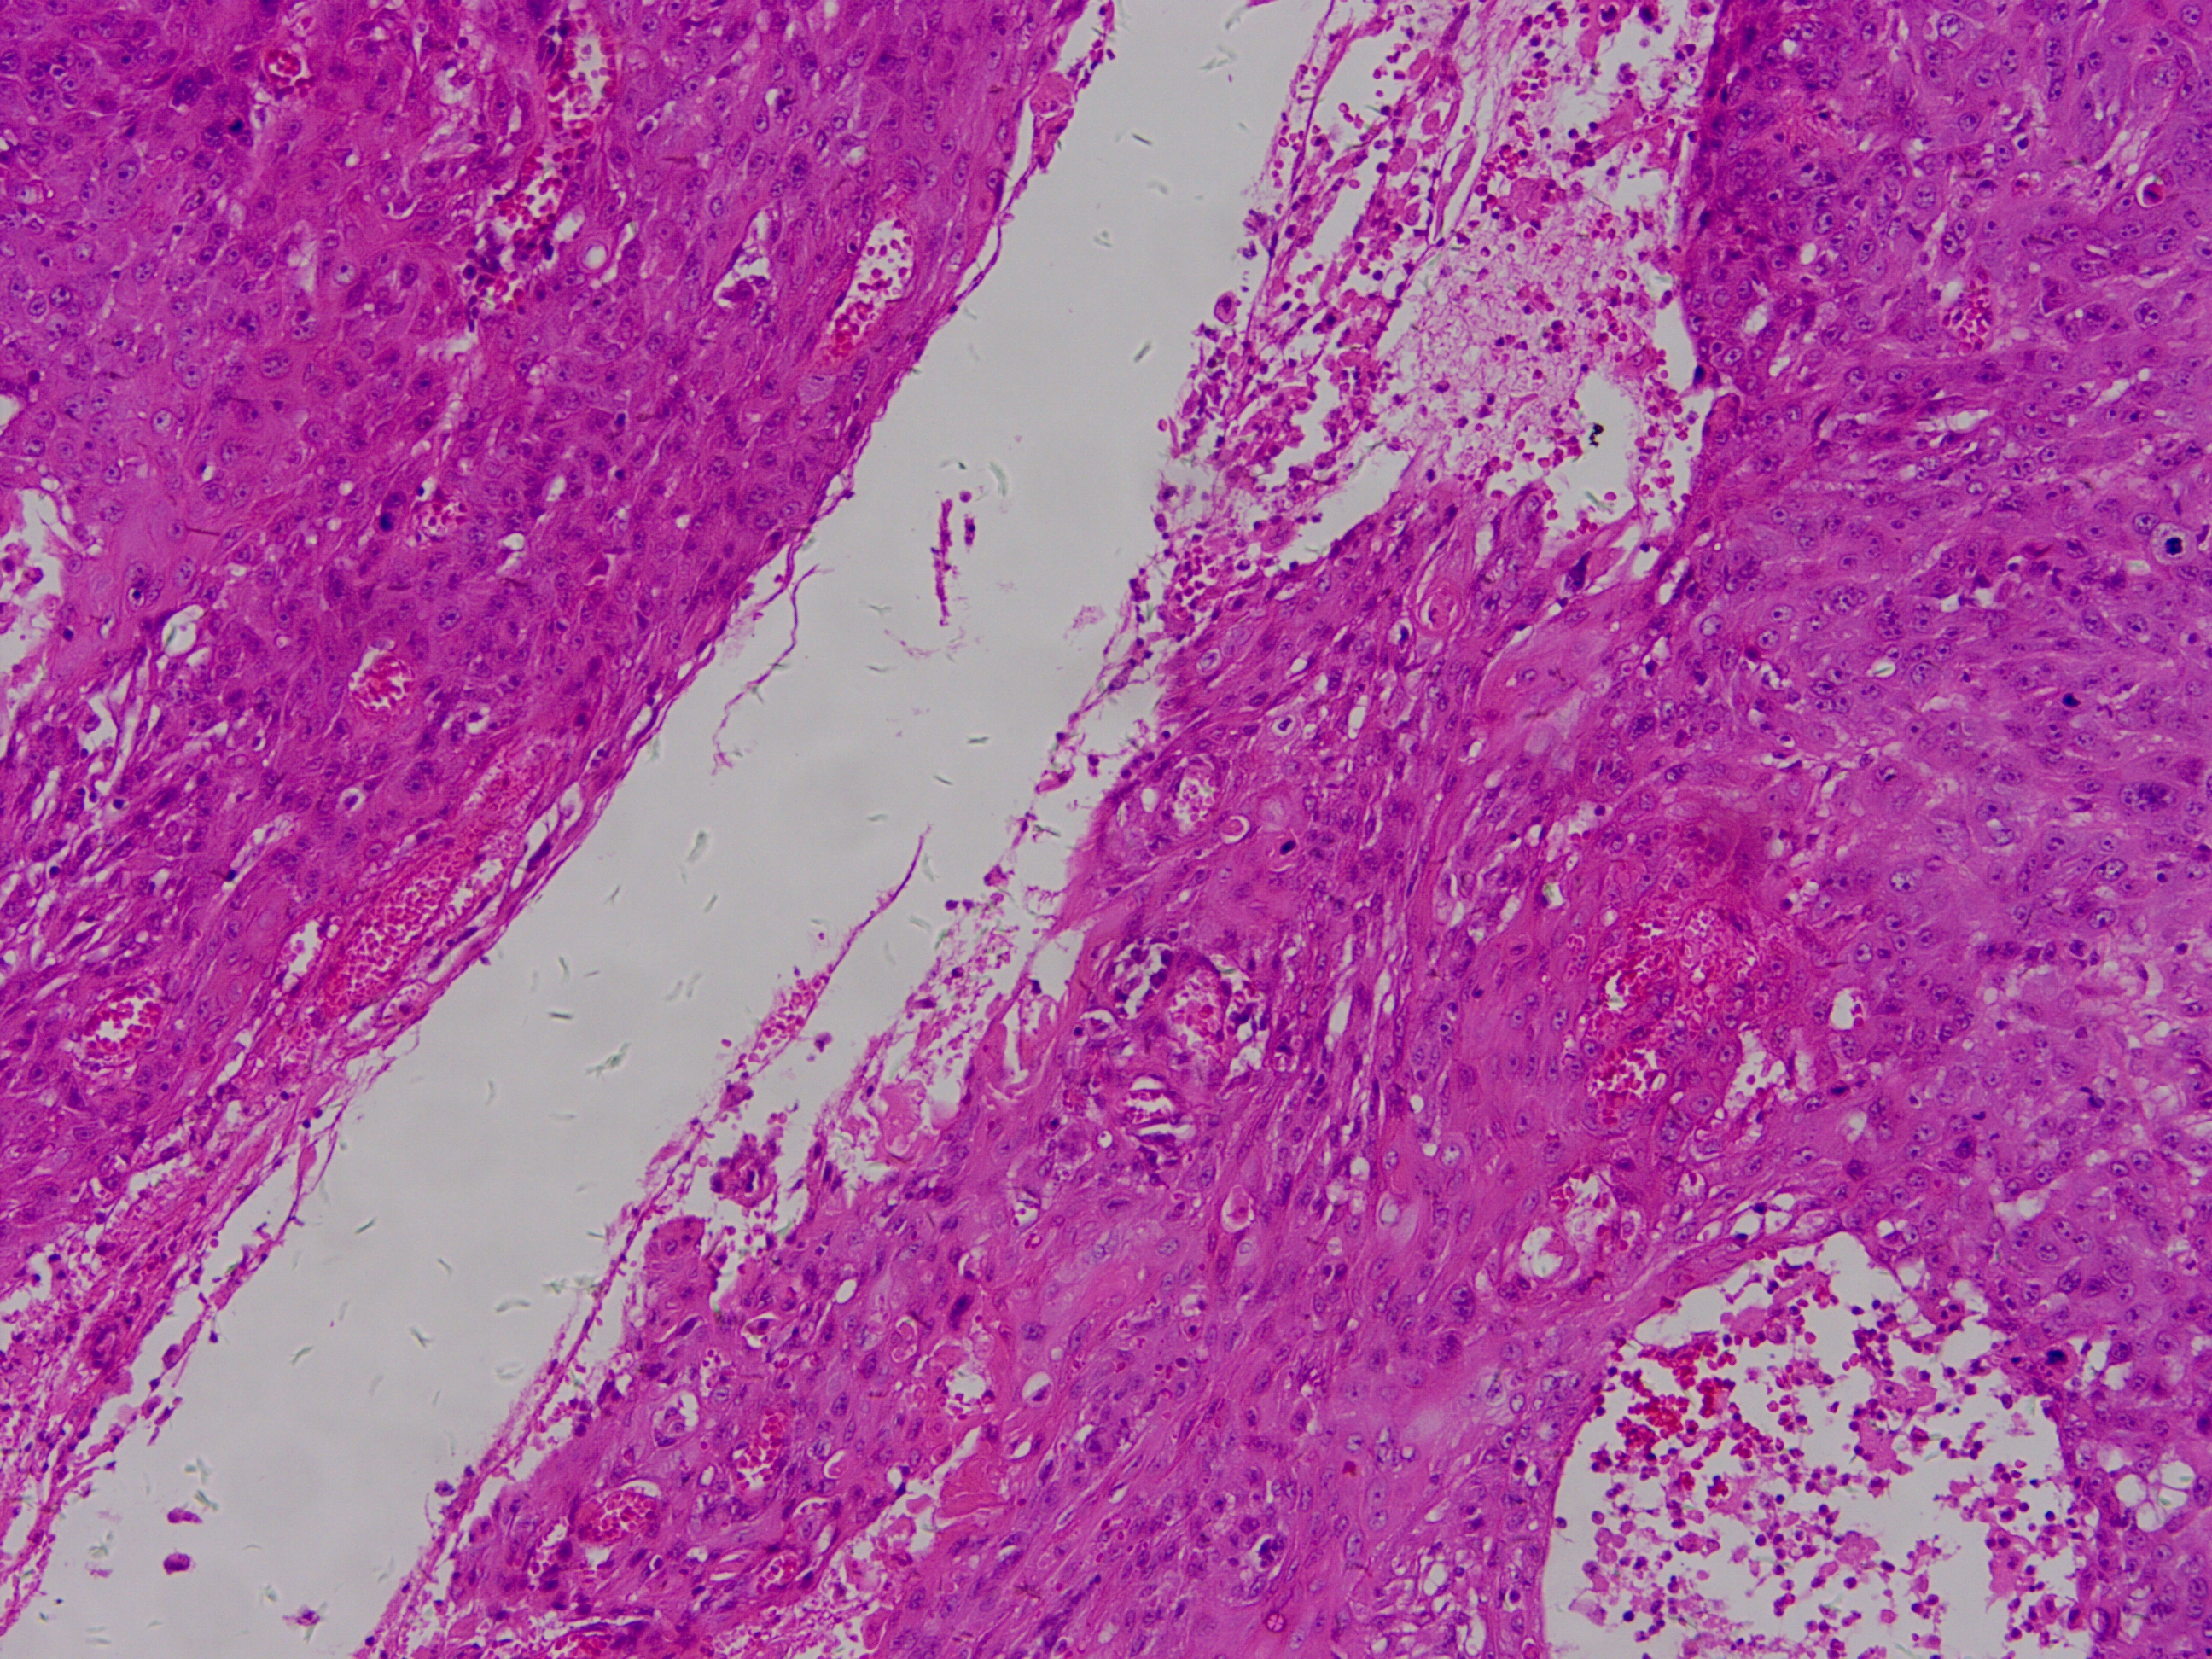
(H&E, original magnification x100)
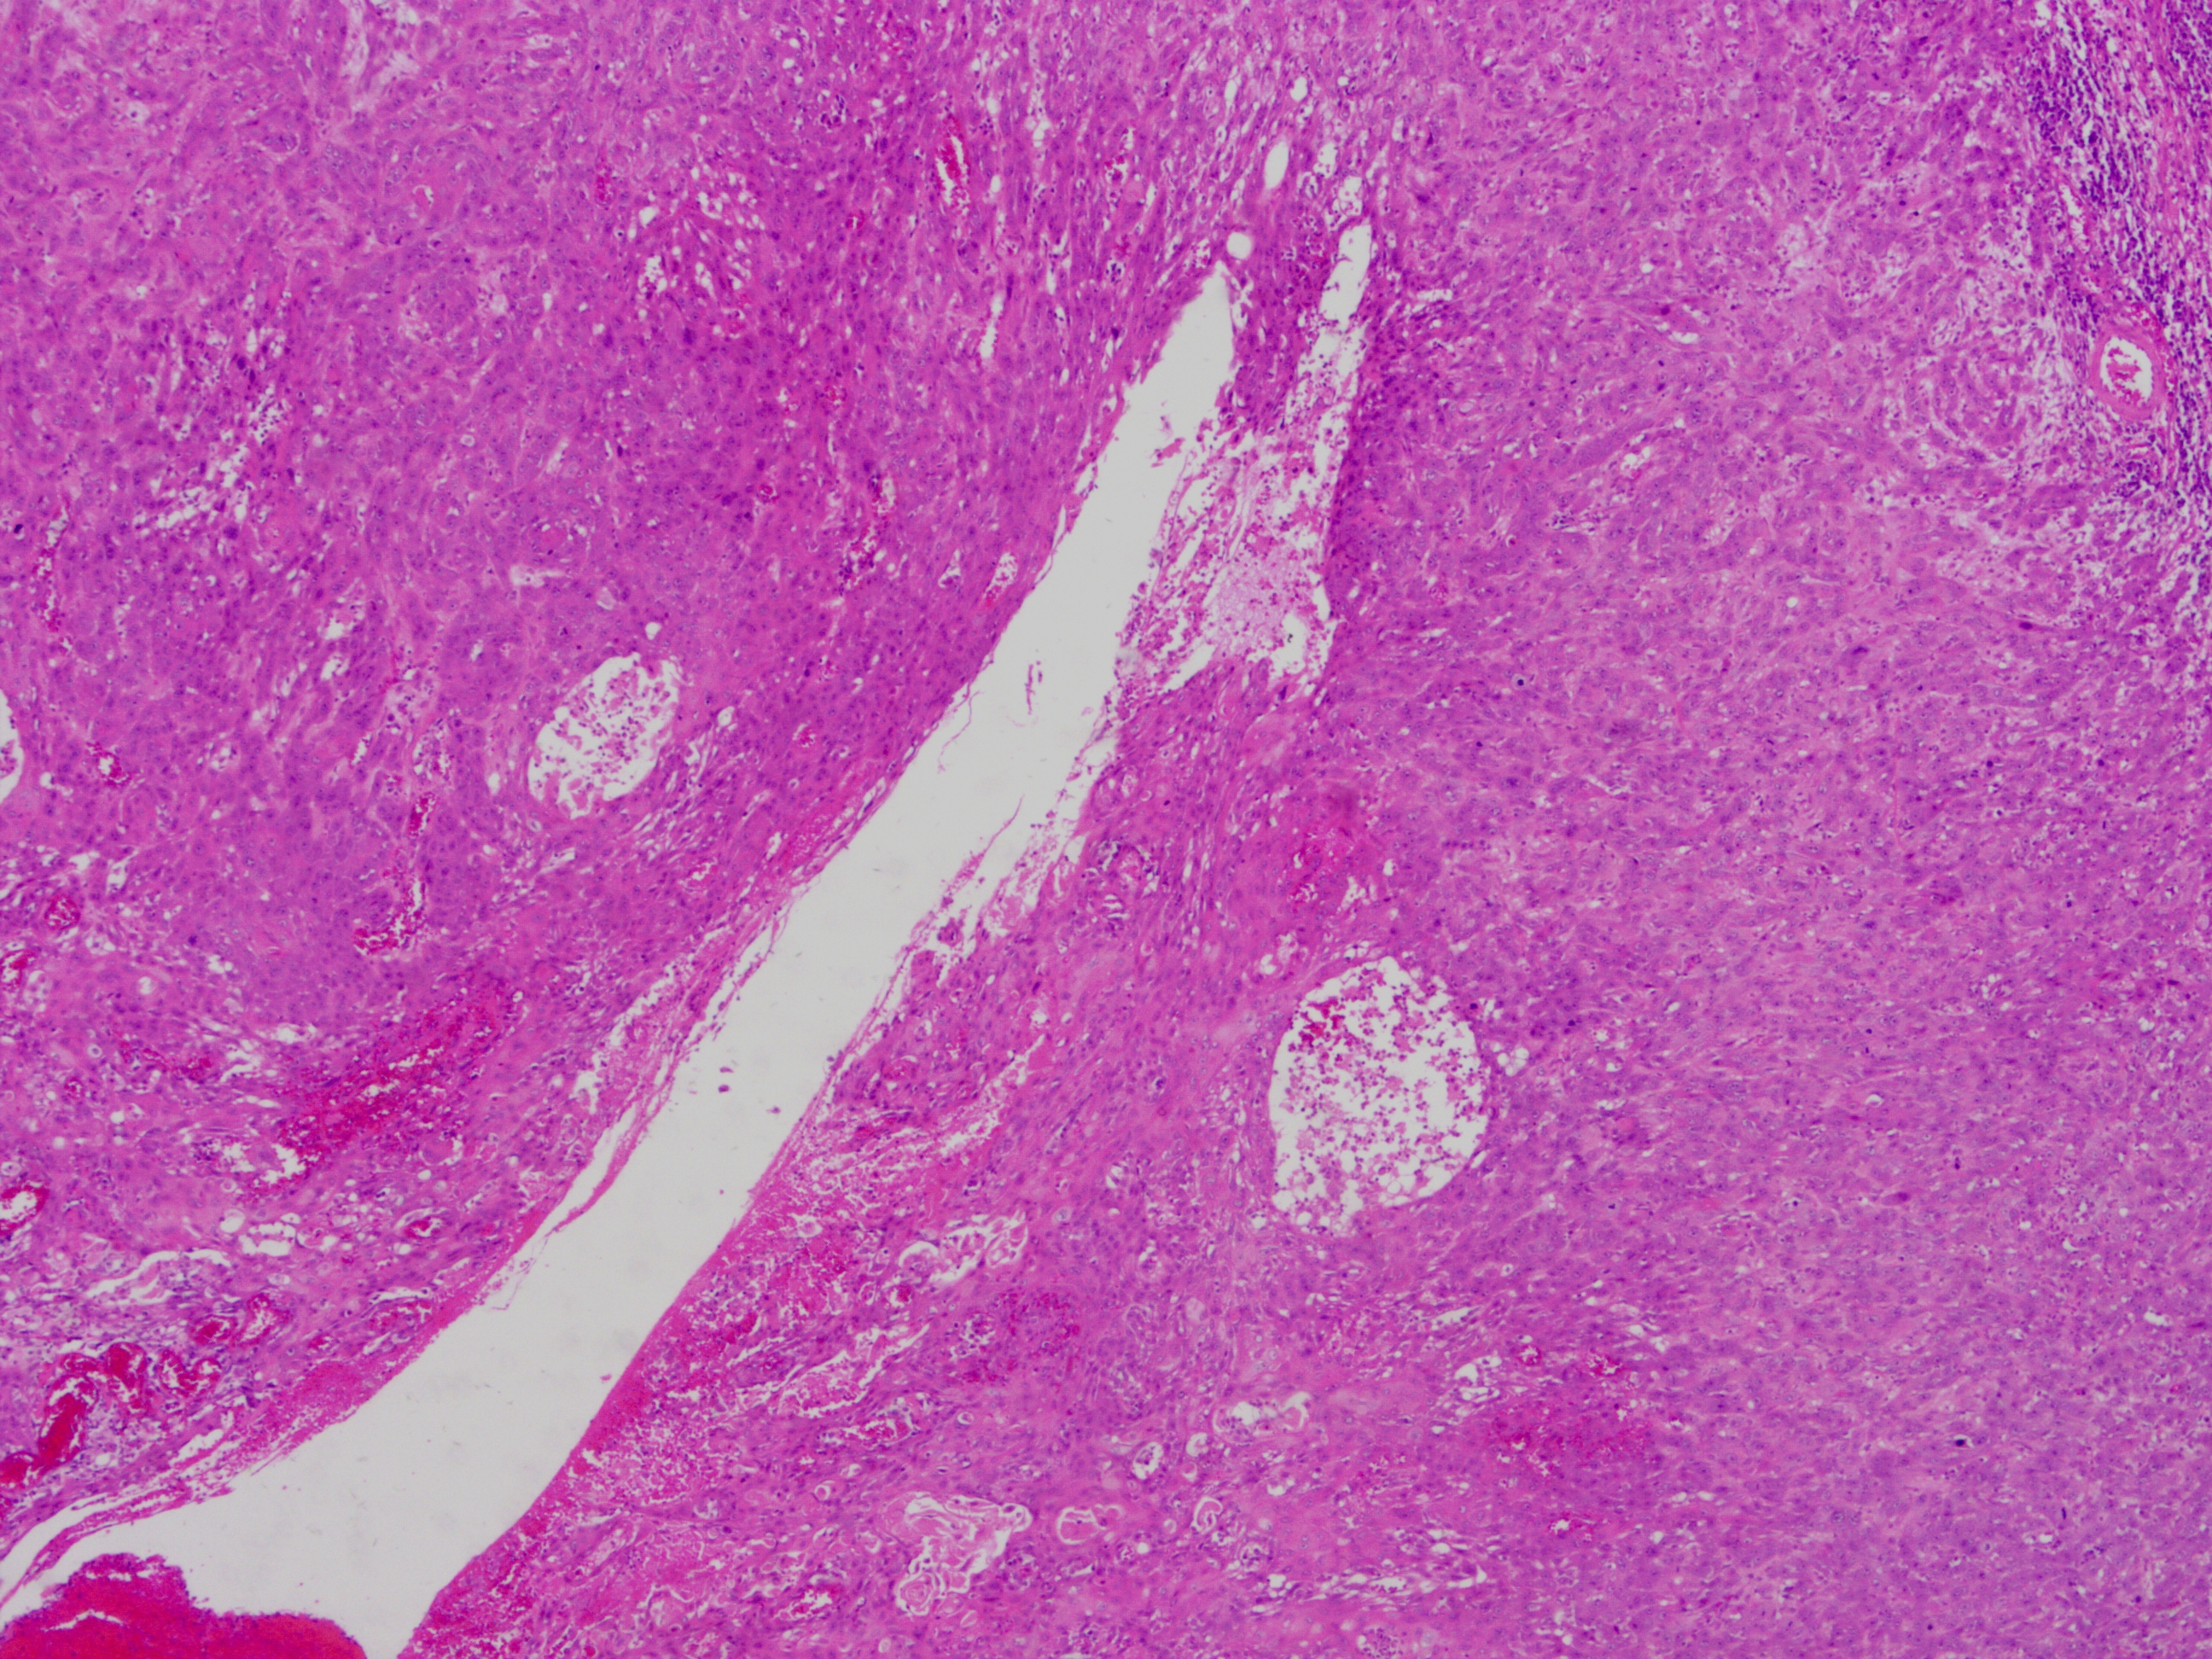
(H&E, original magnification x40)
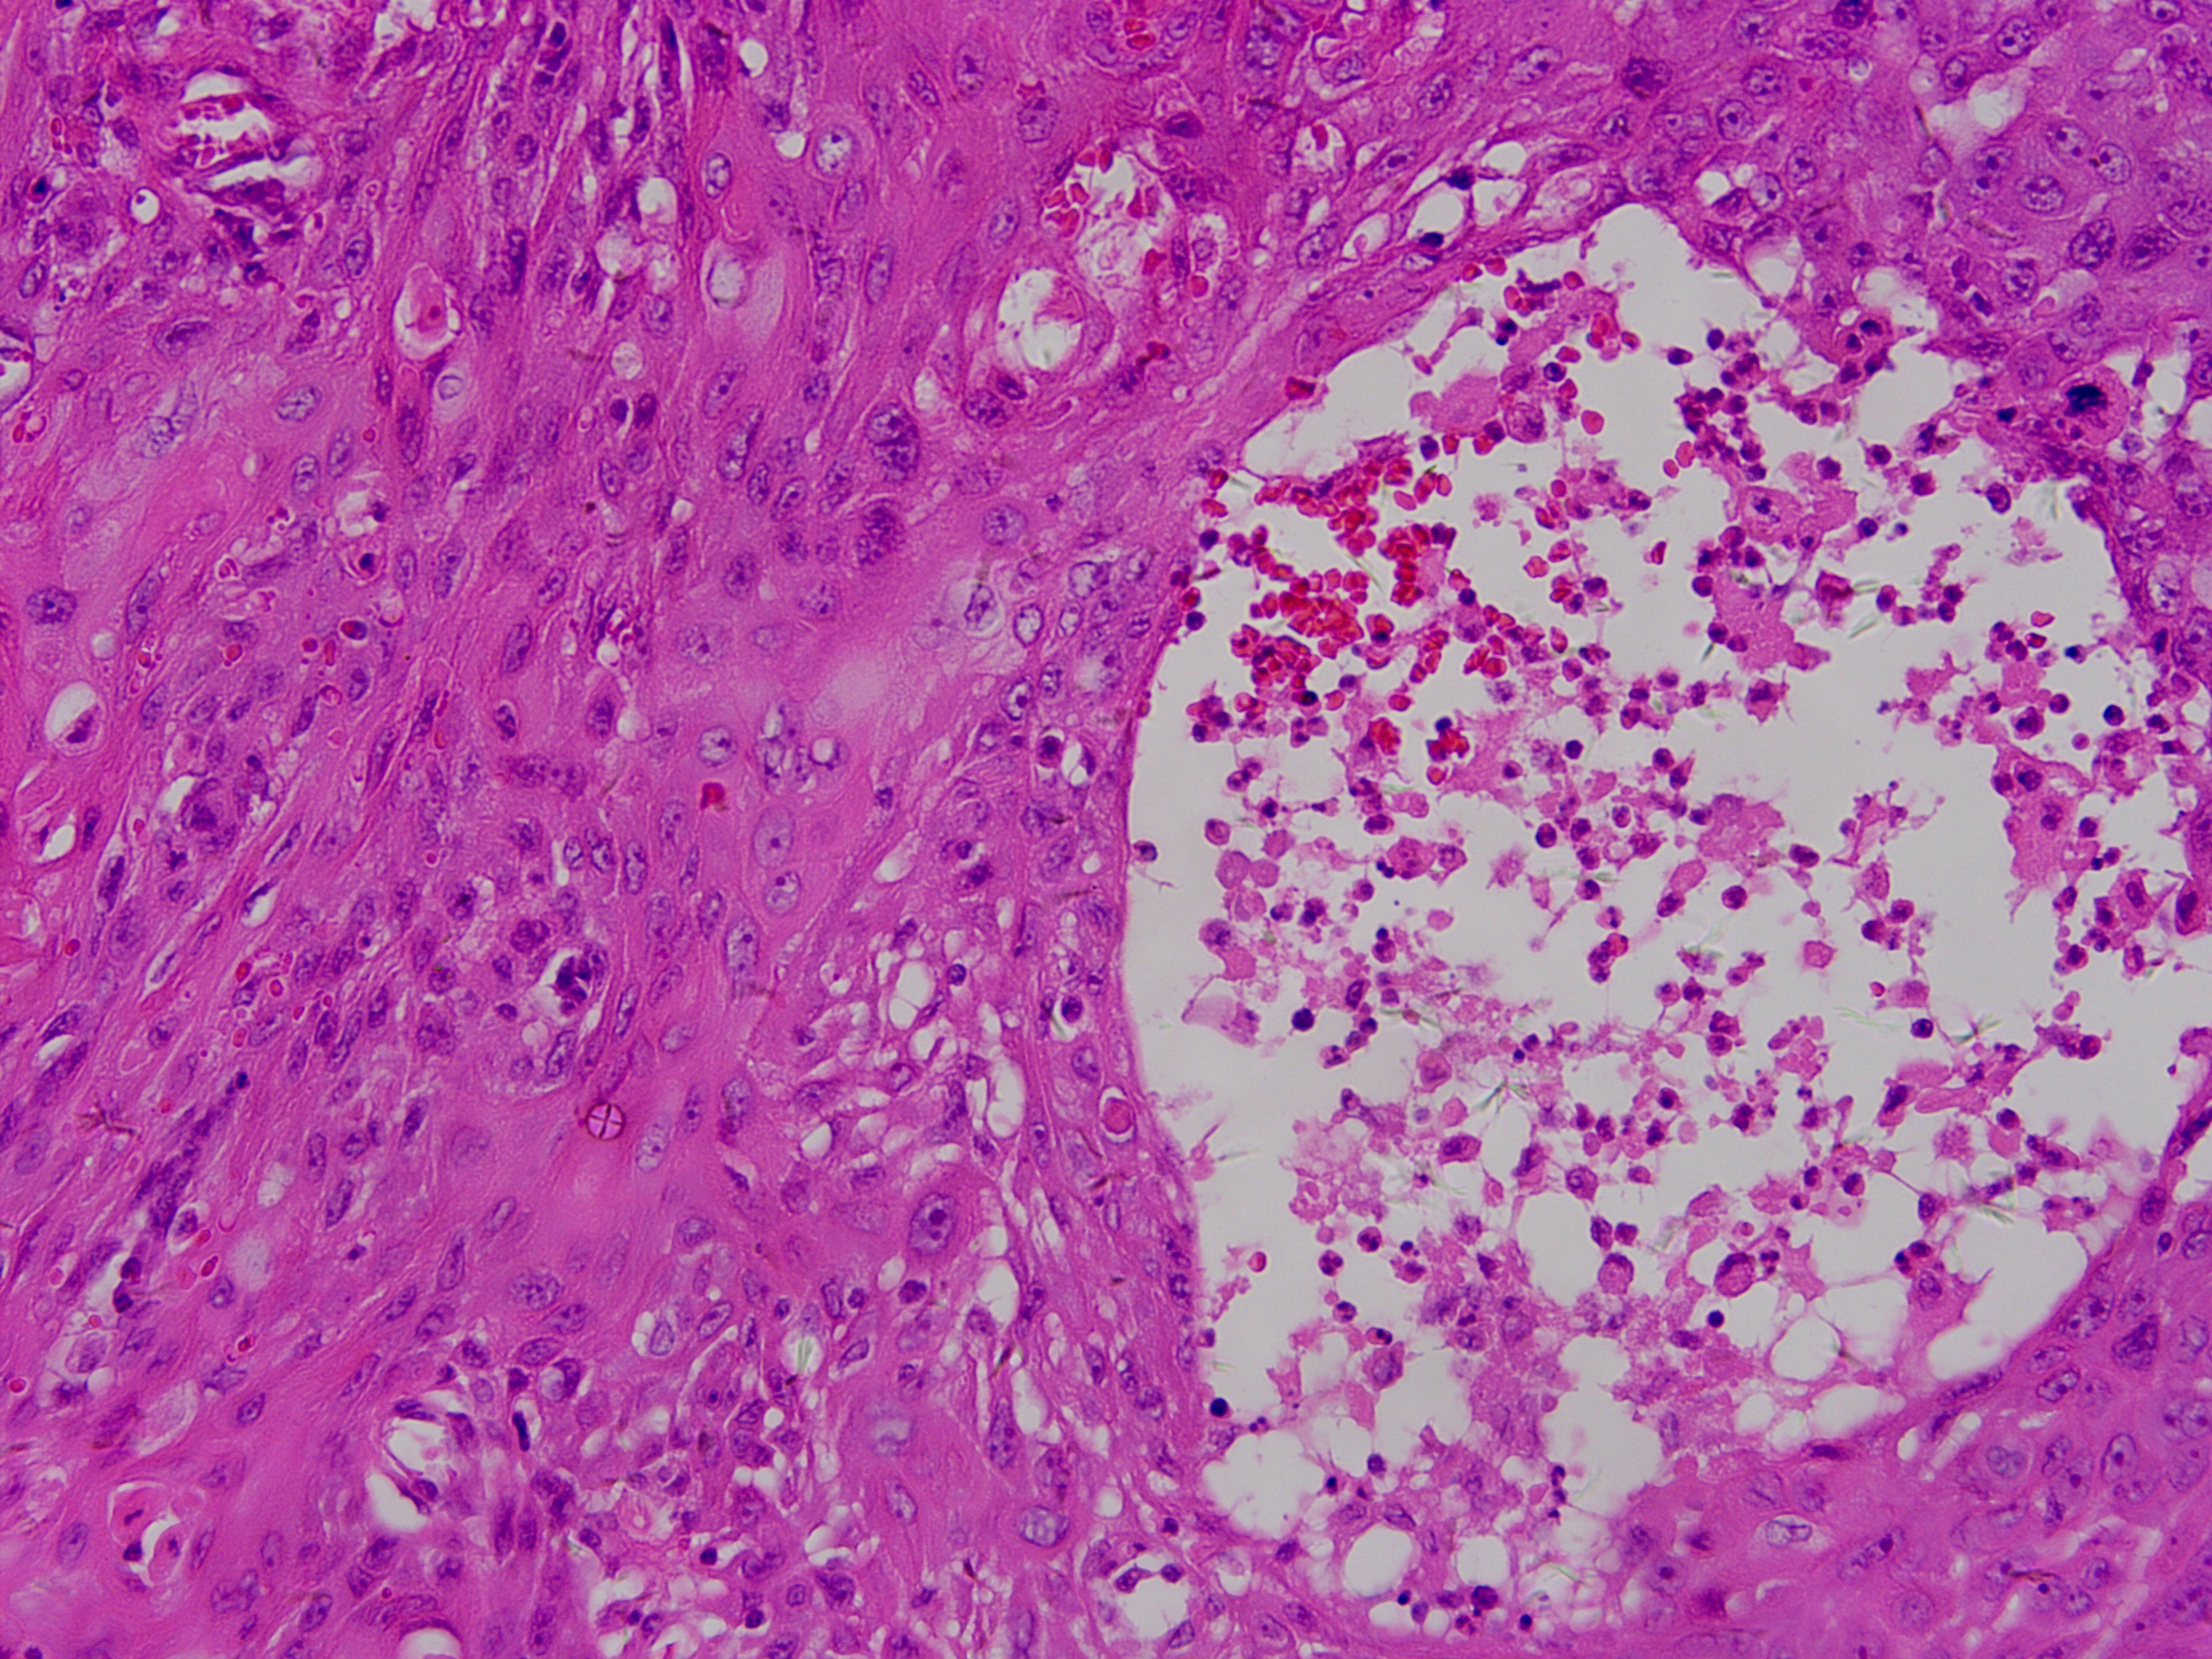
(H&E, original magnification x200)
Formalin-fixed, paraffin-embedded tissue from the tongue, stained with H&E; three views of one area from the tumor core.
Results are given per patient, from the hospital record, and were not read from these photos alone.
The patient's tumor was reported as moderately differentiated squamous cell carcinoma (G2). The patient's record lists metastasis to head and neck lymph nodes. There is no record of vascular invasion or perineural invasion (PNI). The surgical margin was recorded as negative.